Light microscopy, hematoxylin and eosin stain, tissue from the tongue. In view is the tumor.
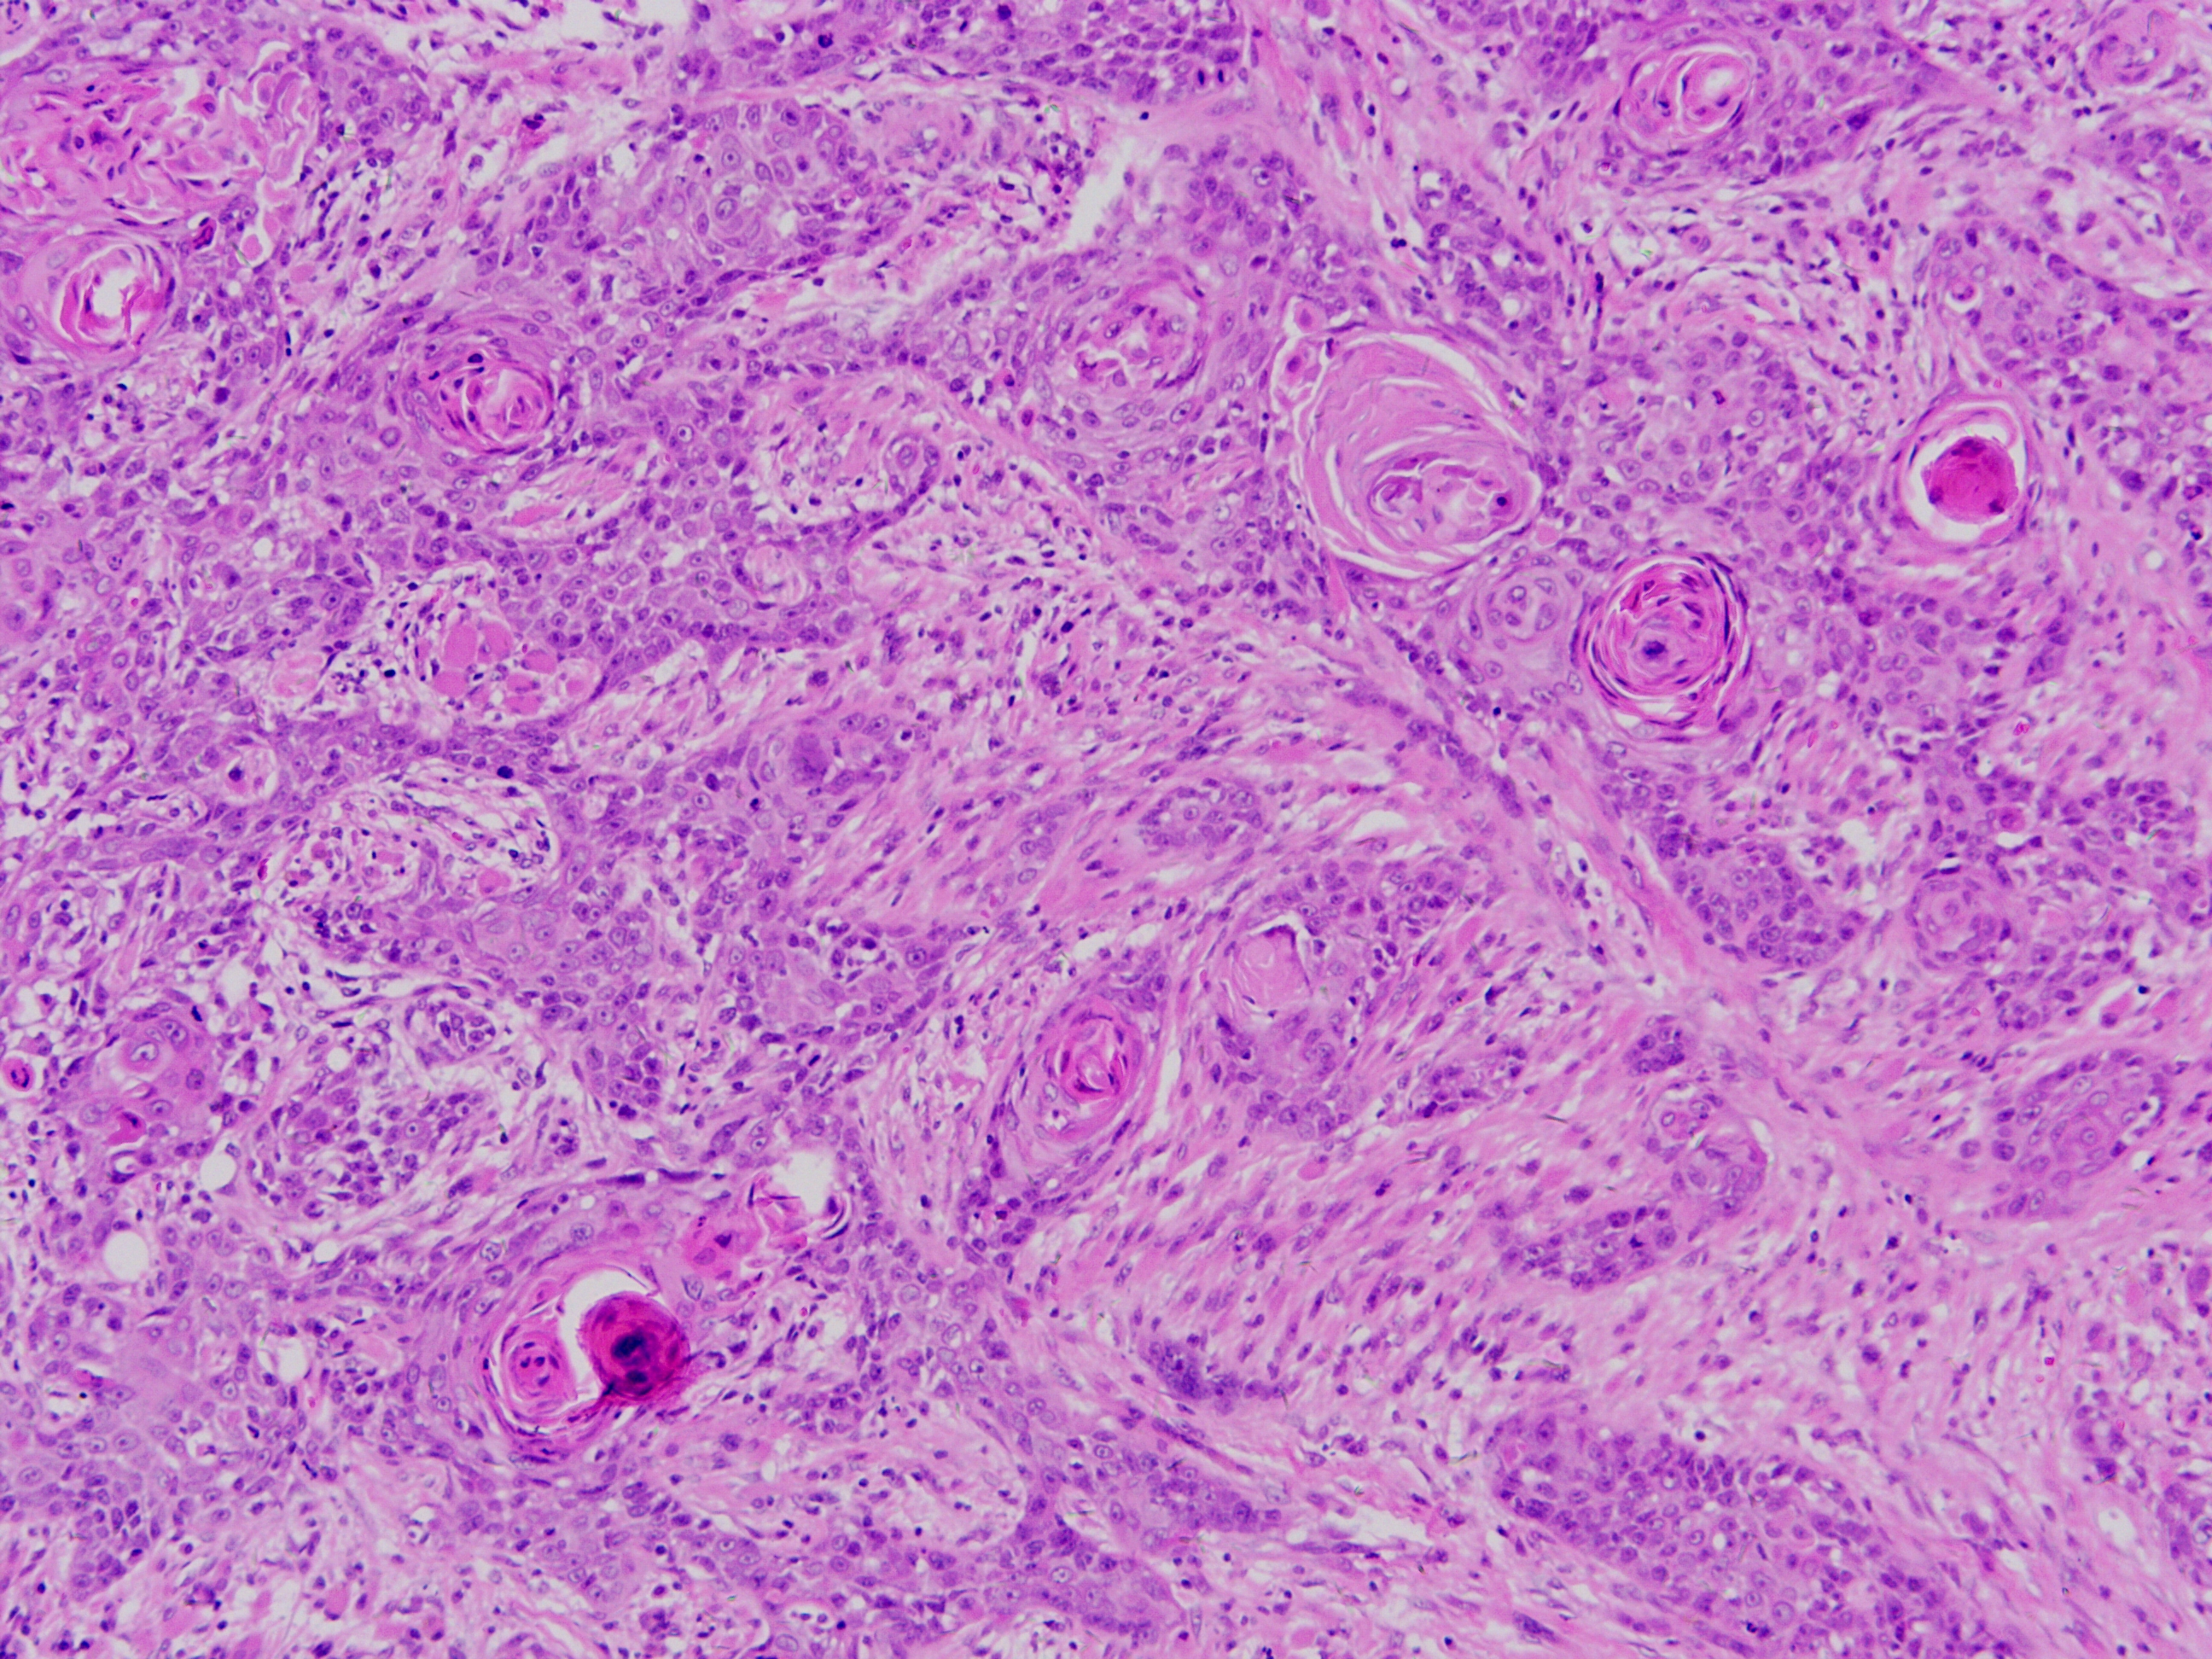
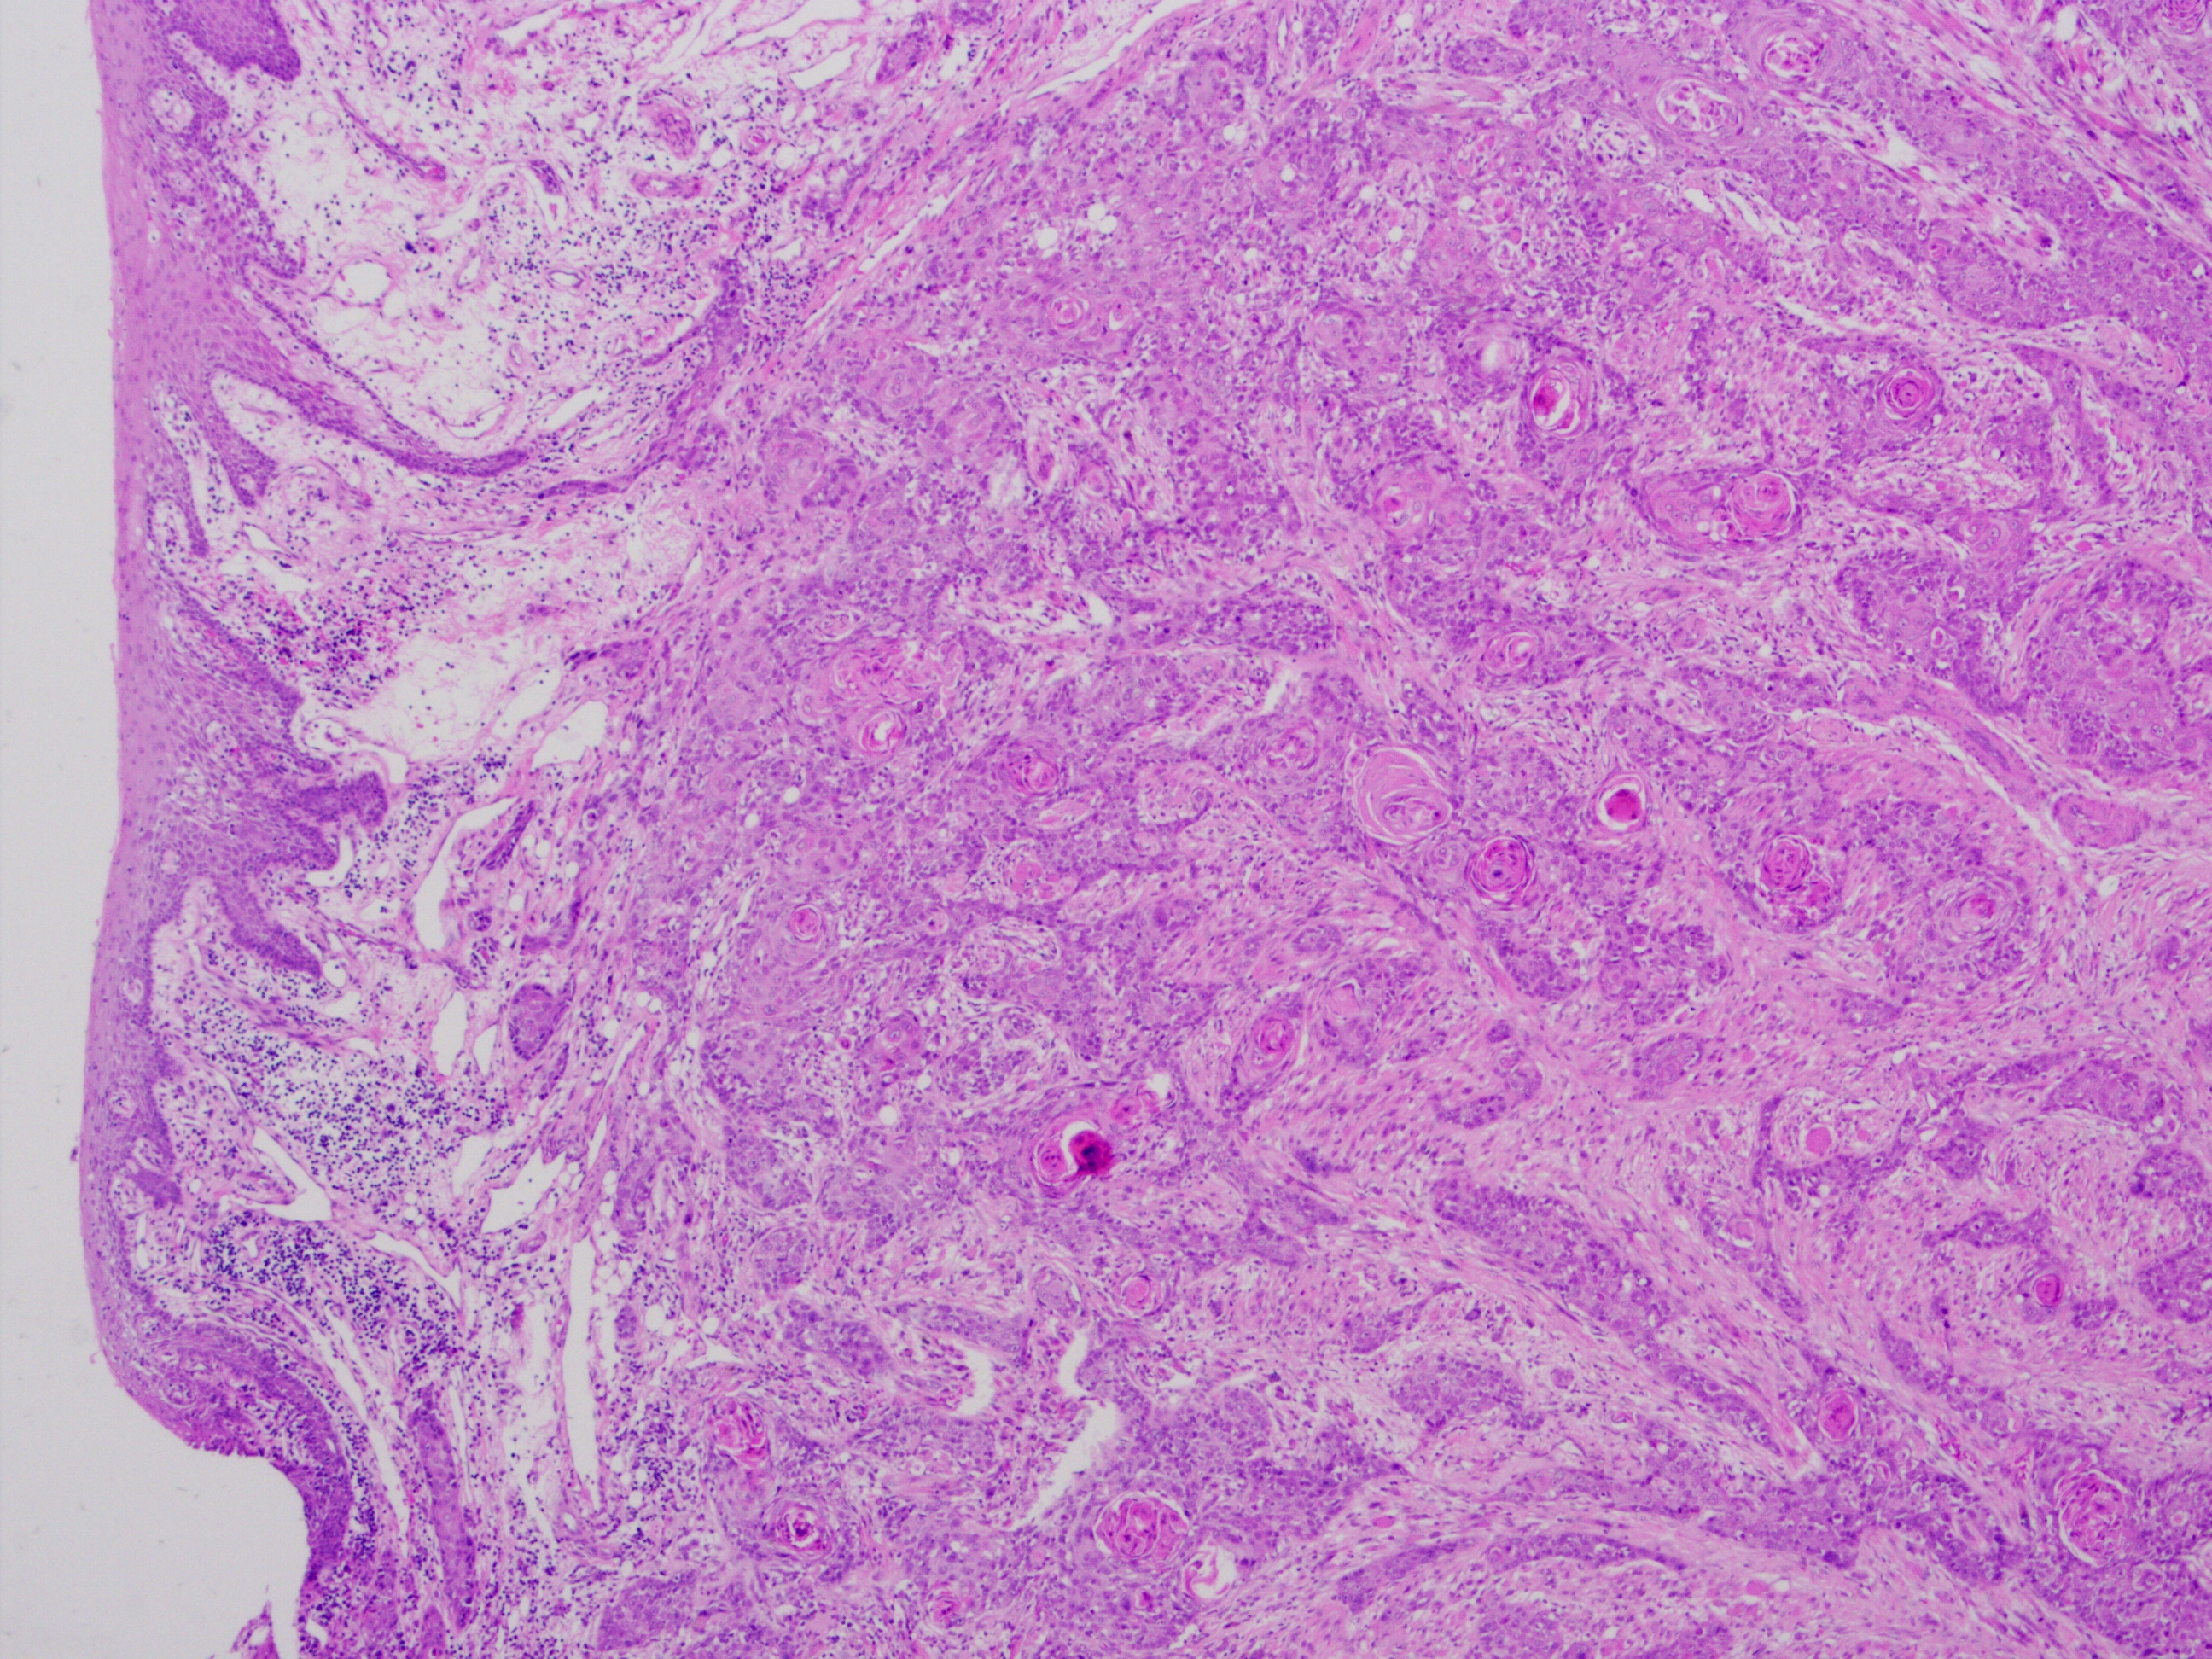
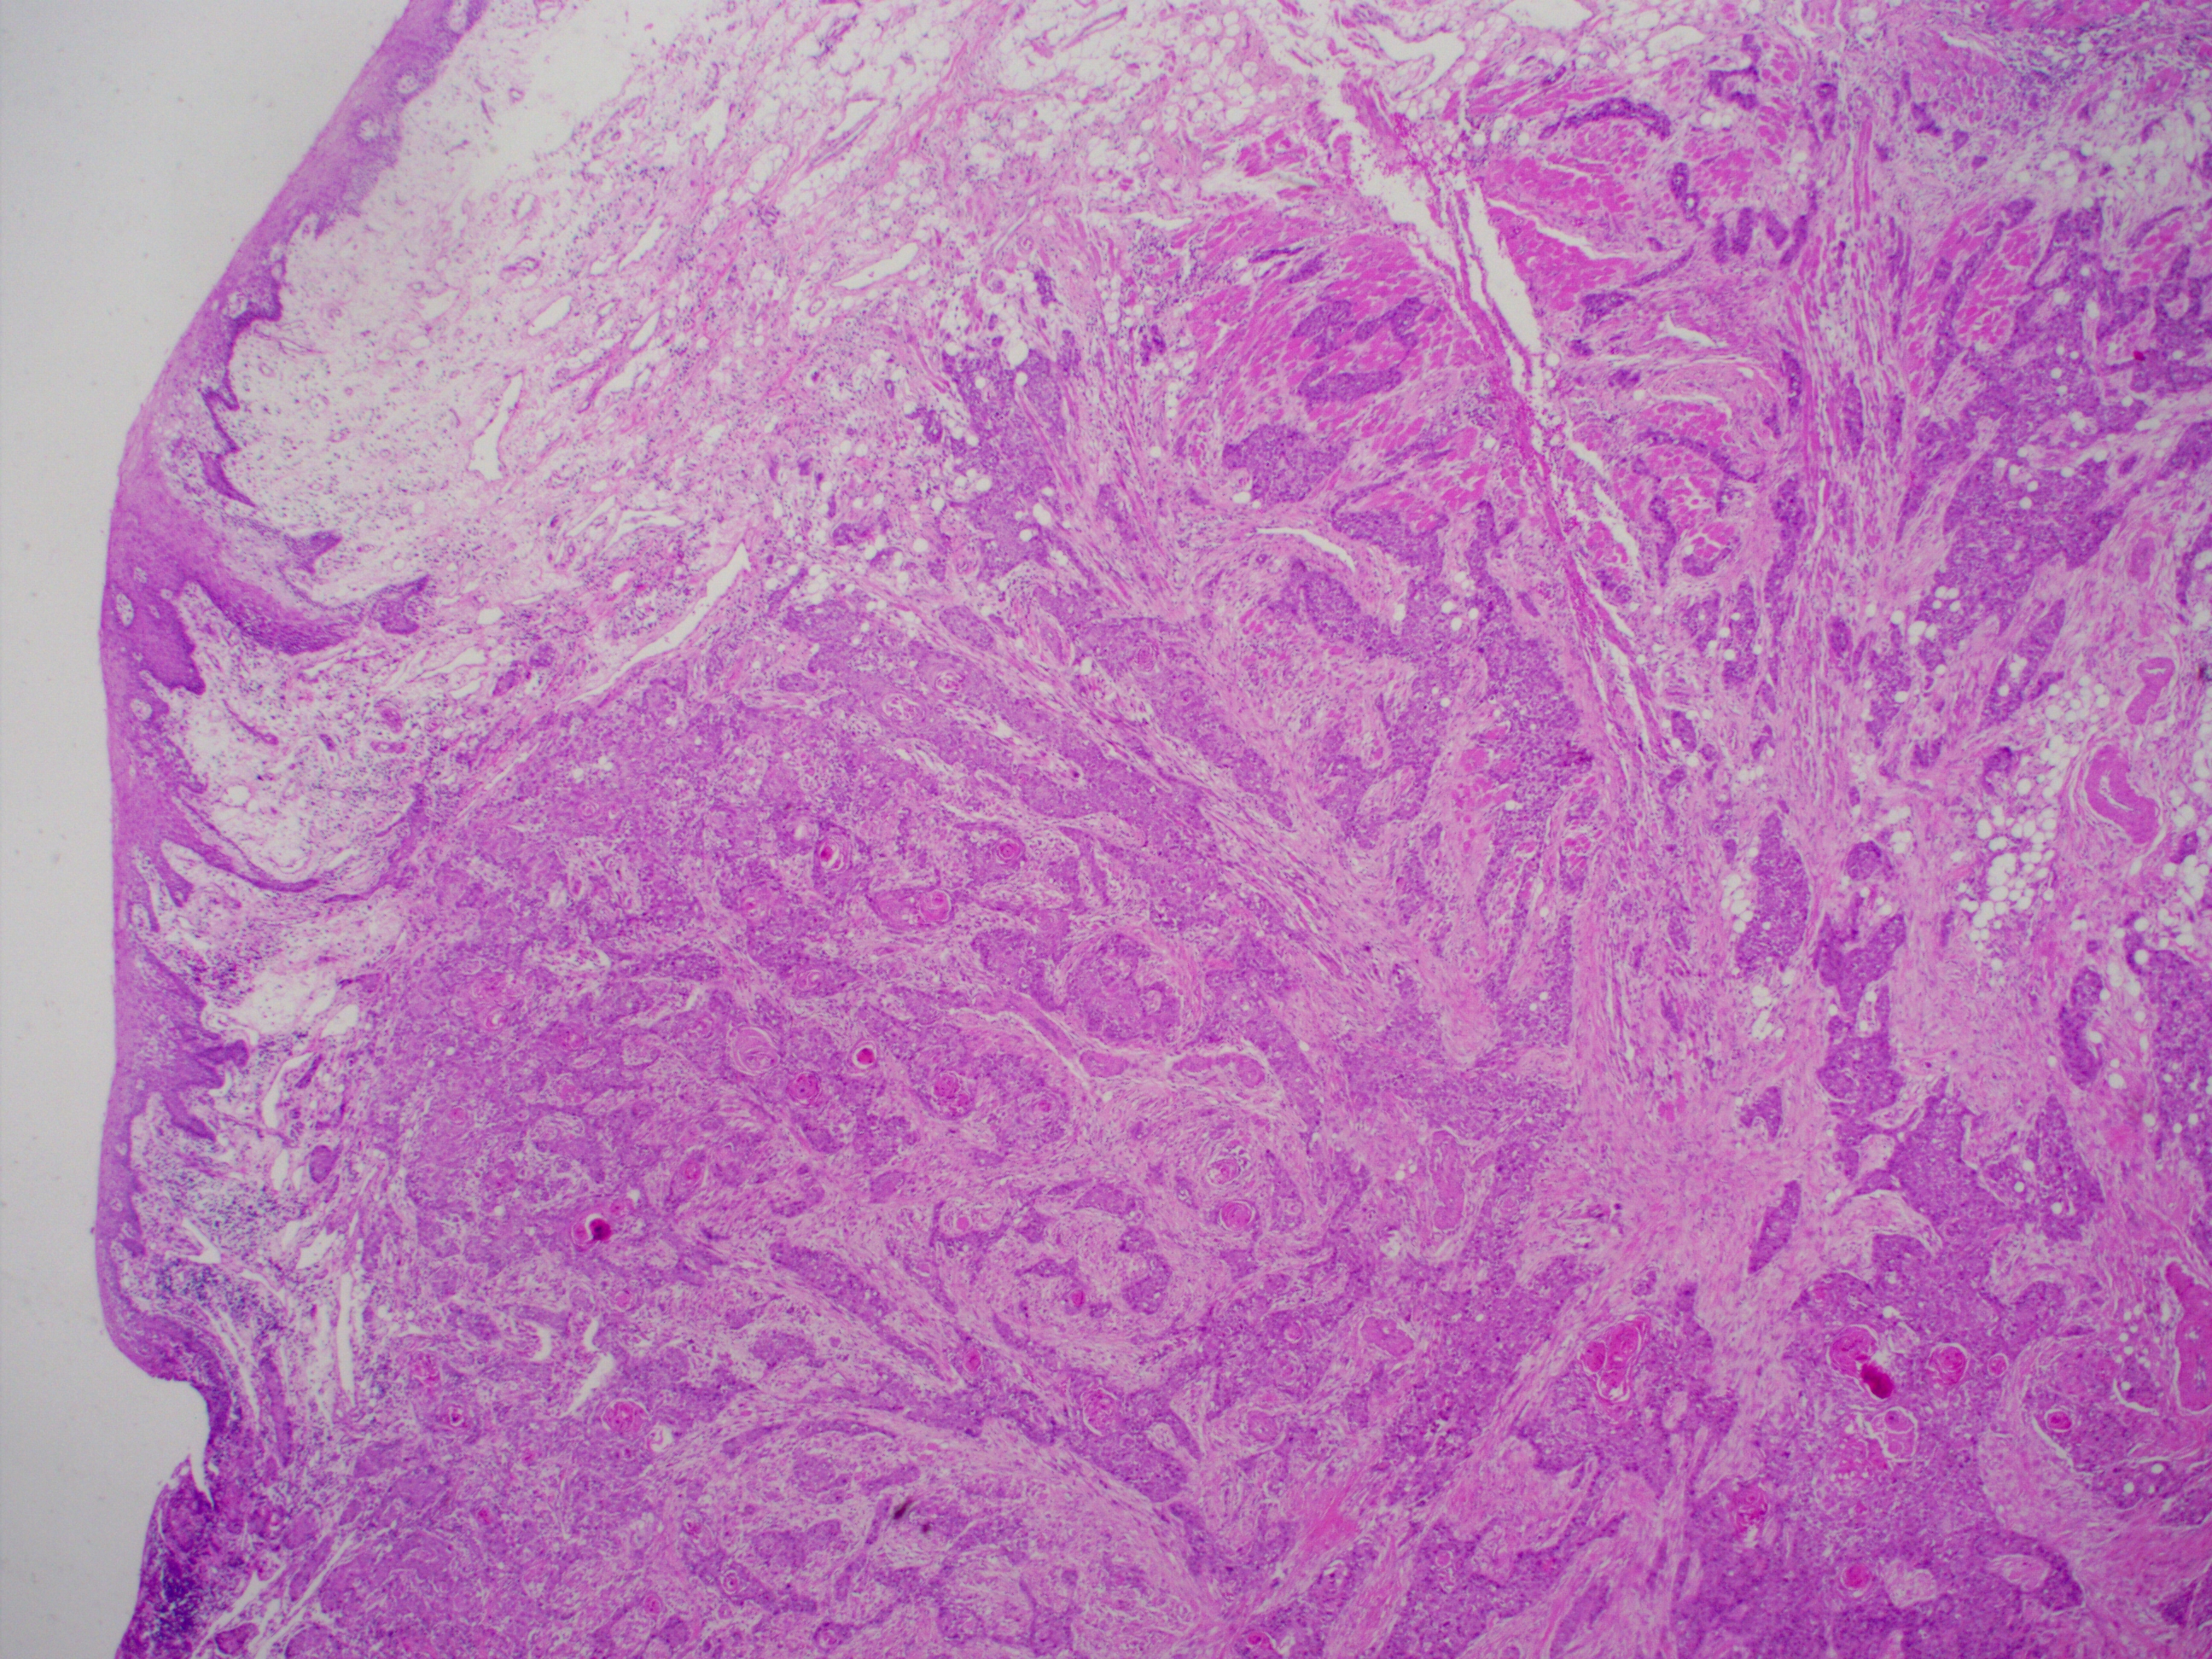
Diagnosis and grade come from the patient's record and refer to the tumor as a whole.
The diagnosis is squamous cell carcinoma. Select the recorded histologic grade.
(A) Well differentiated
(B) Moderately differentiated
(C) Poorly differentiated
Answer: (C) Poorly differentiated.